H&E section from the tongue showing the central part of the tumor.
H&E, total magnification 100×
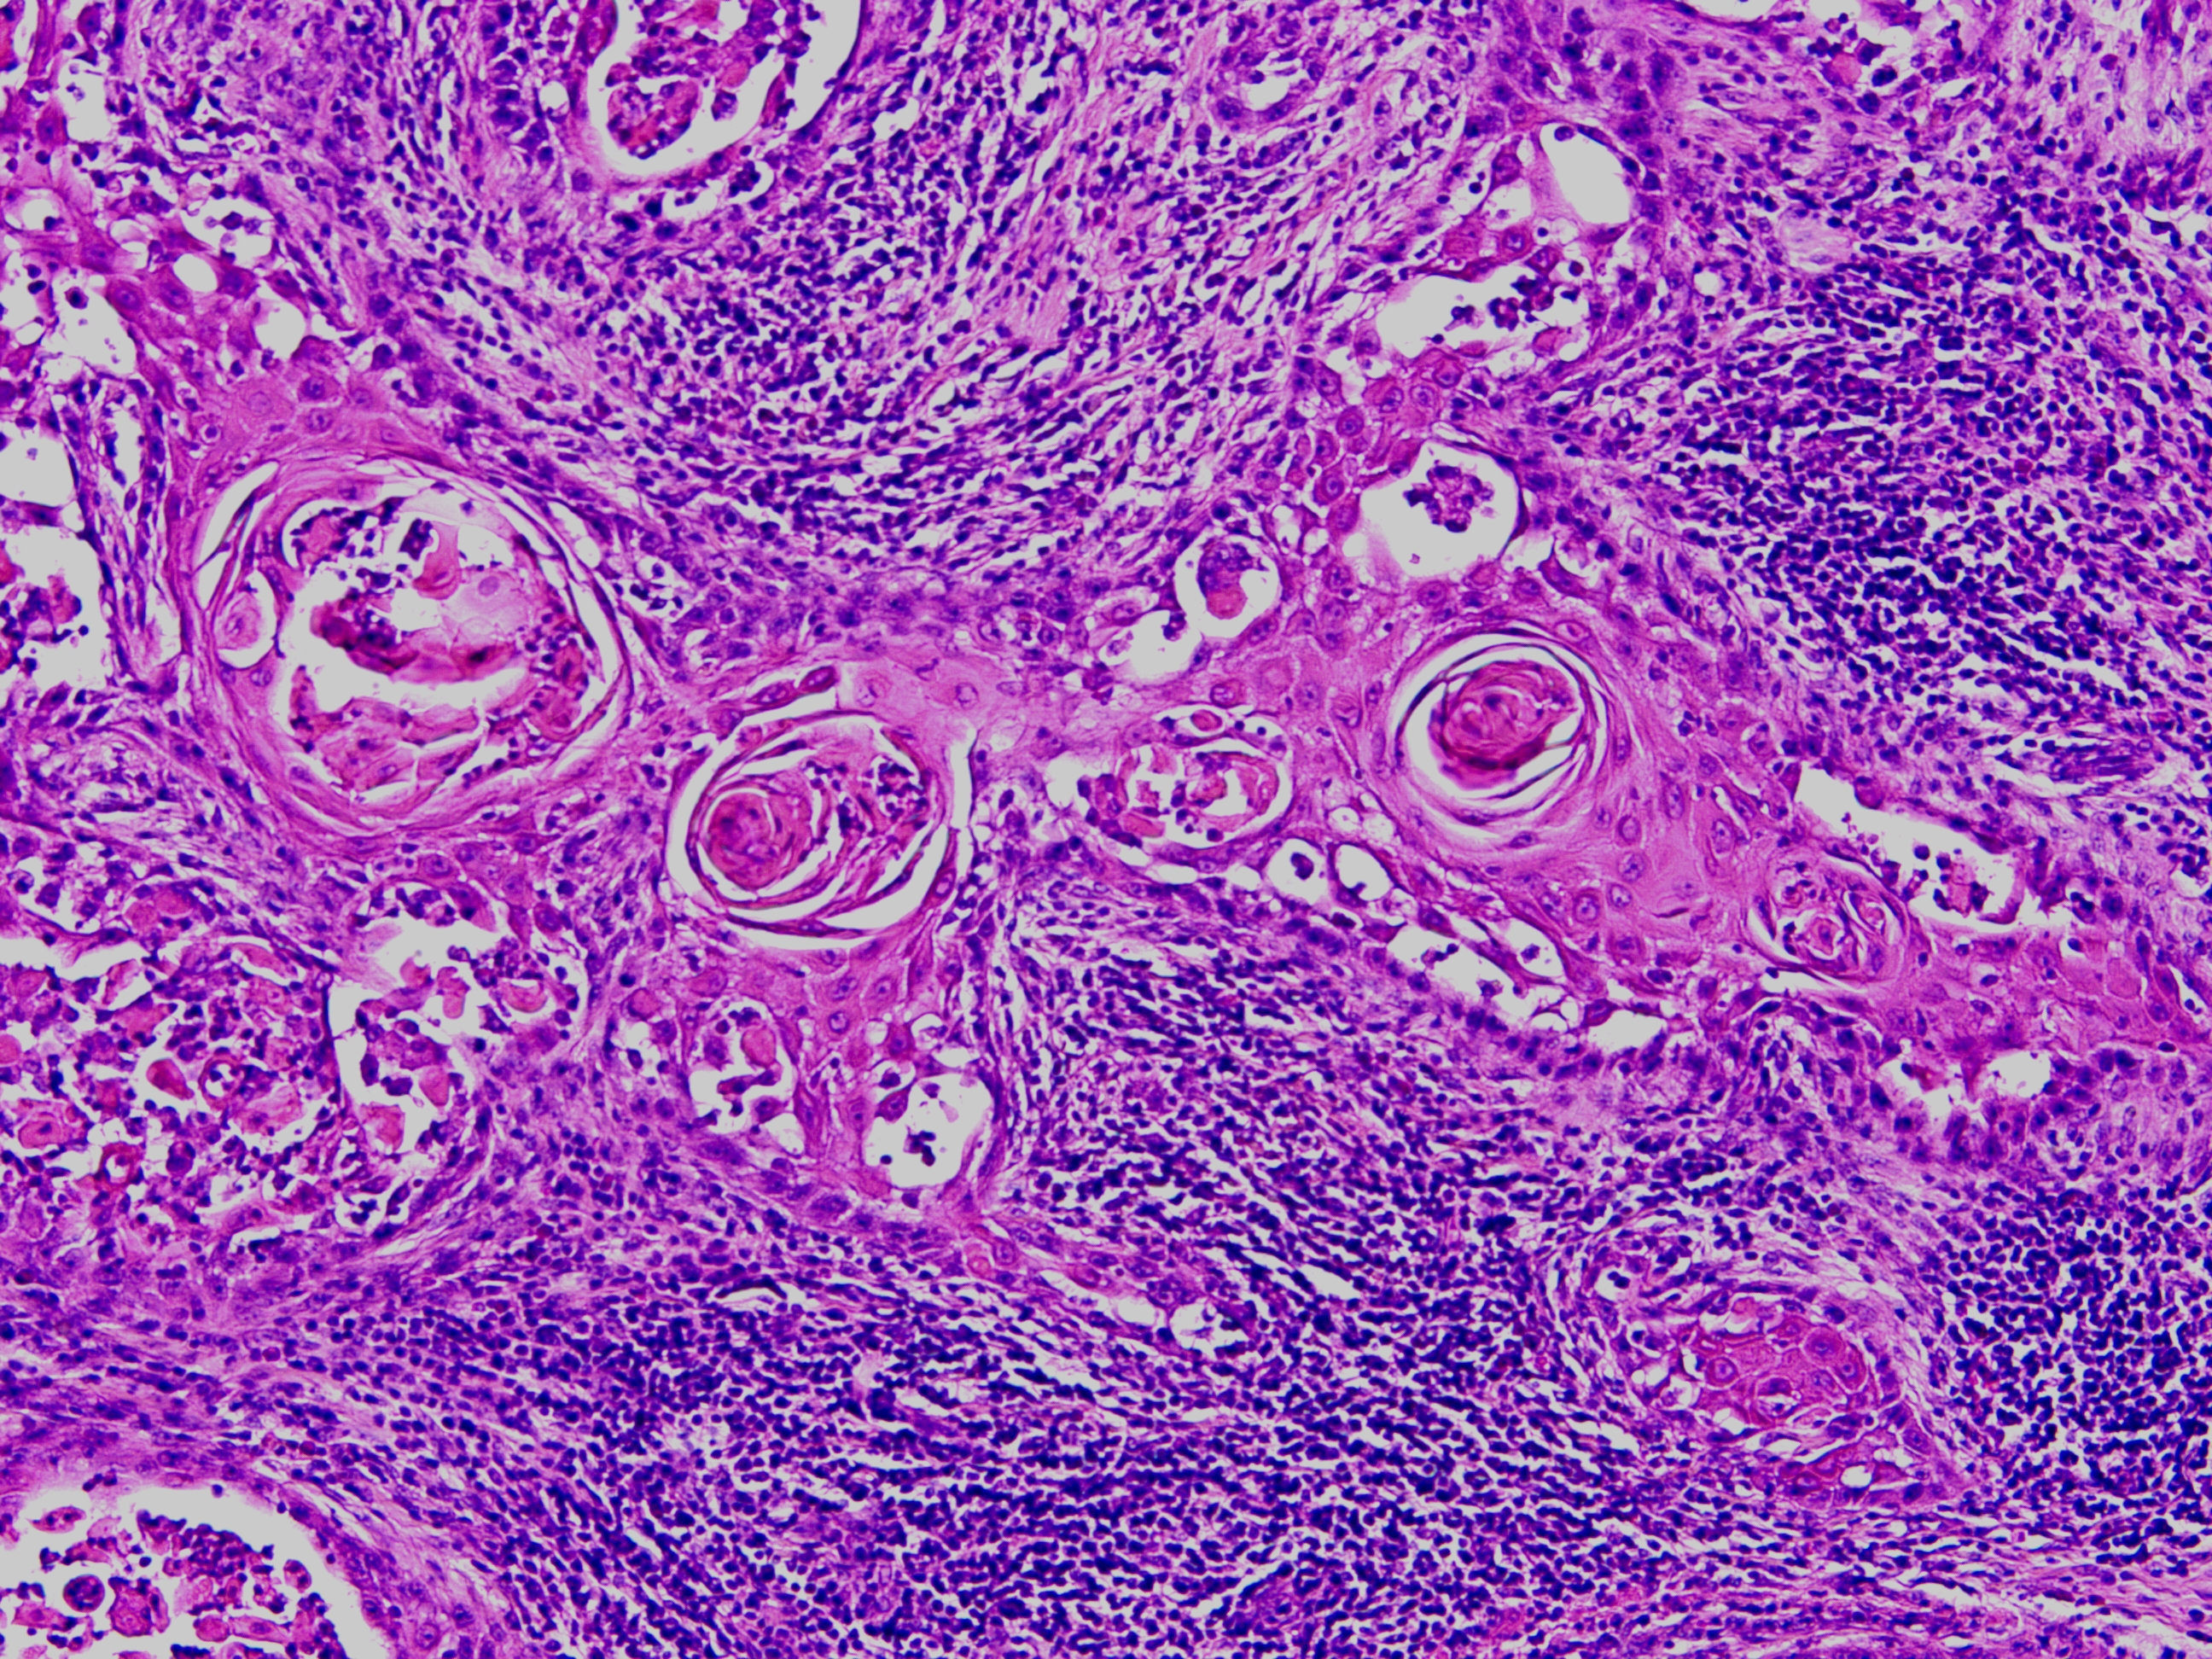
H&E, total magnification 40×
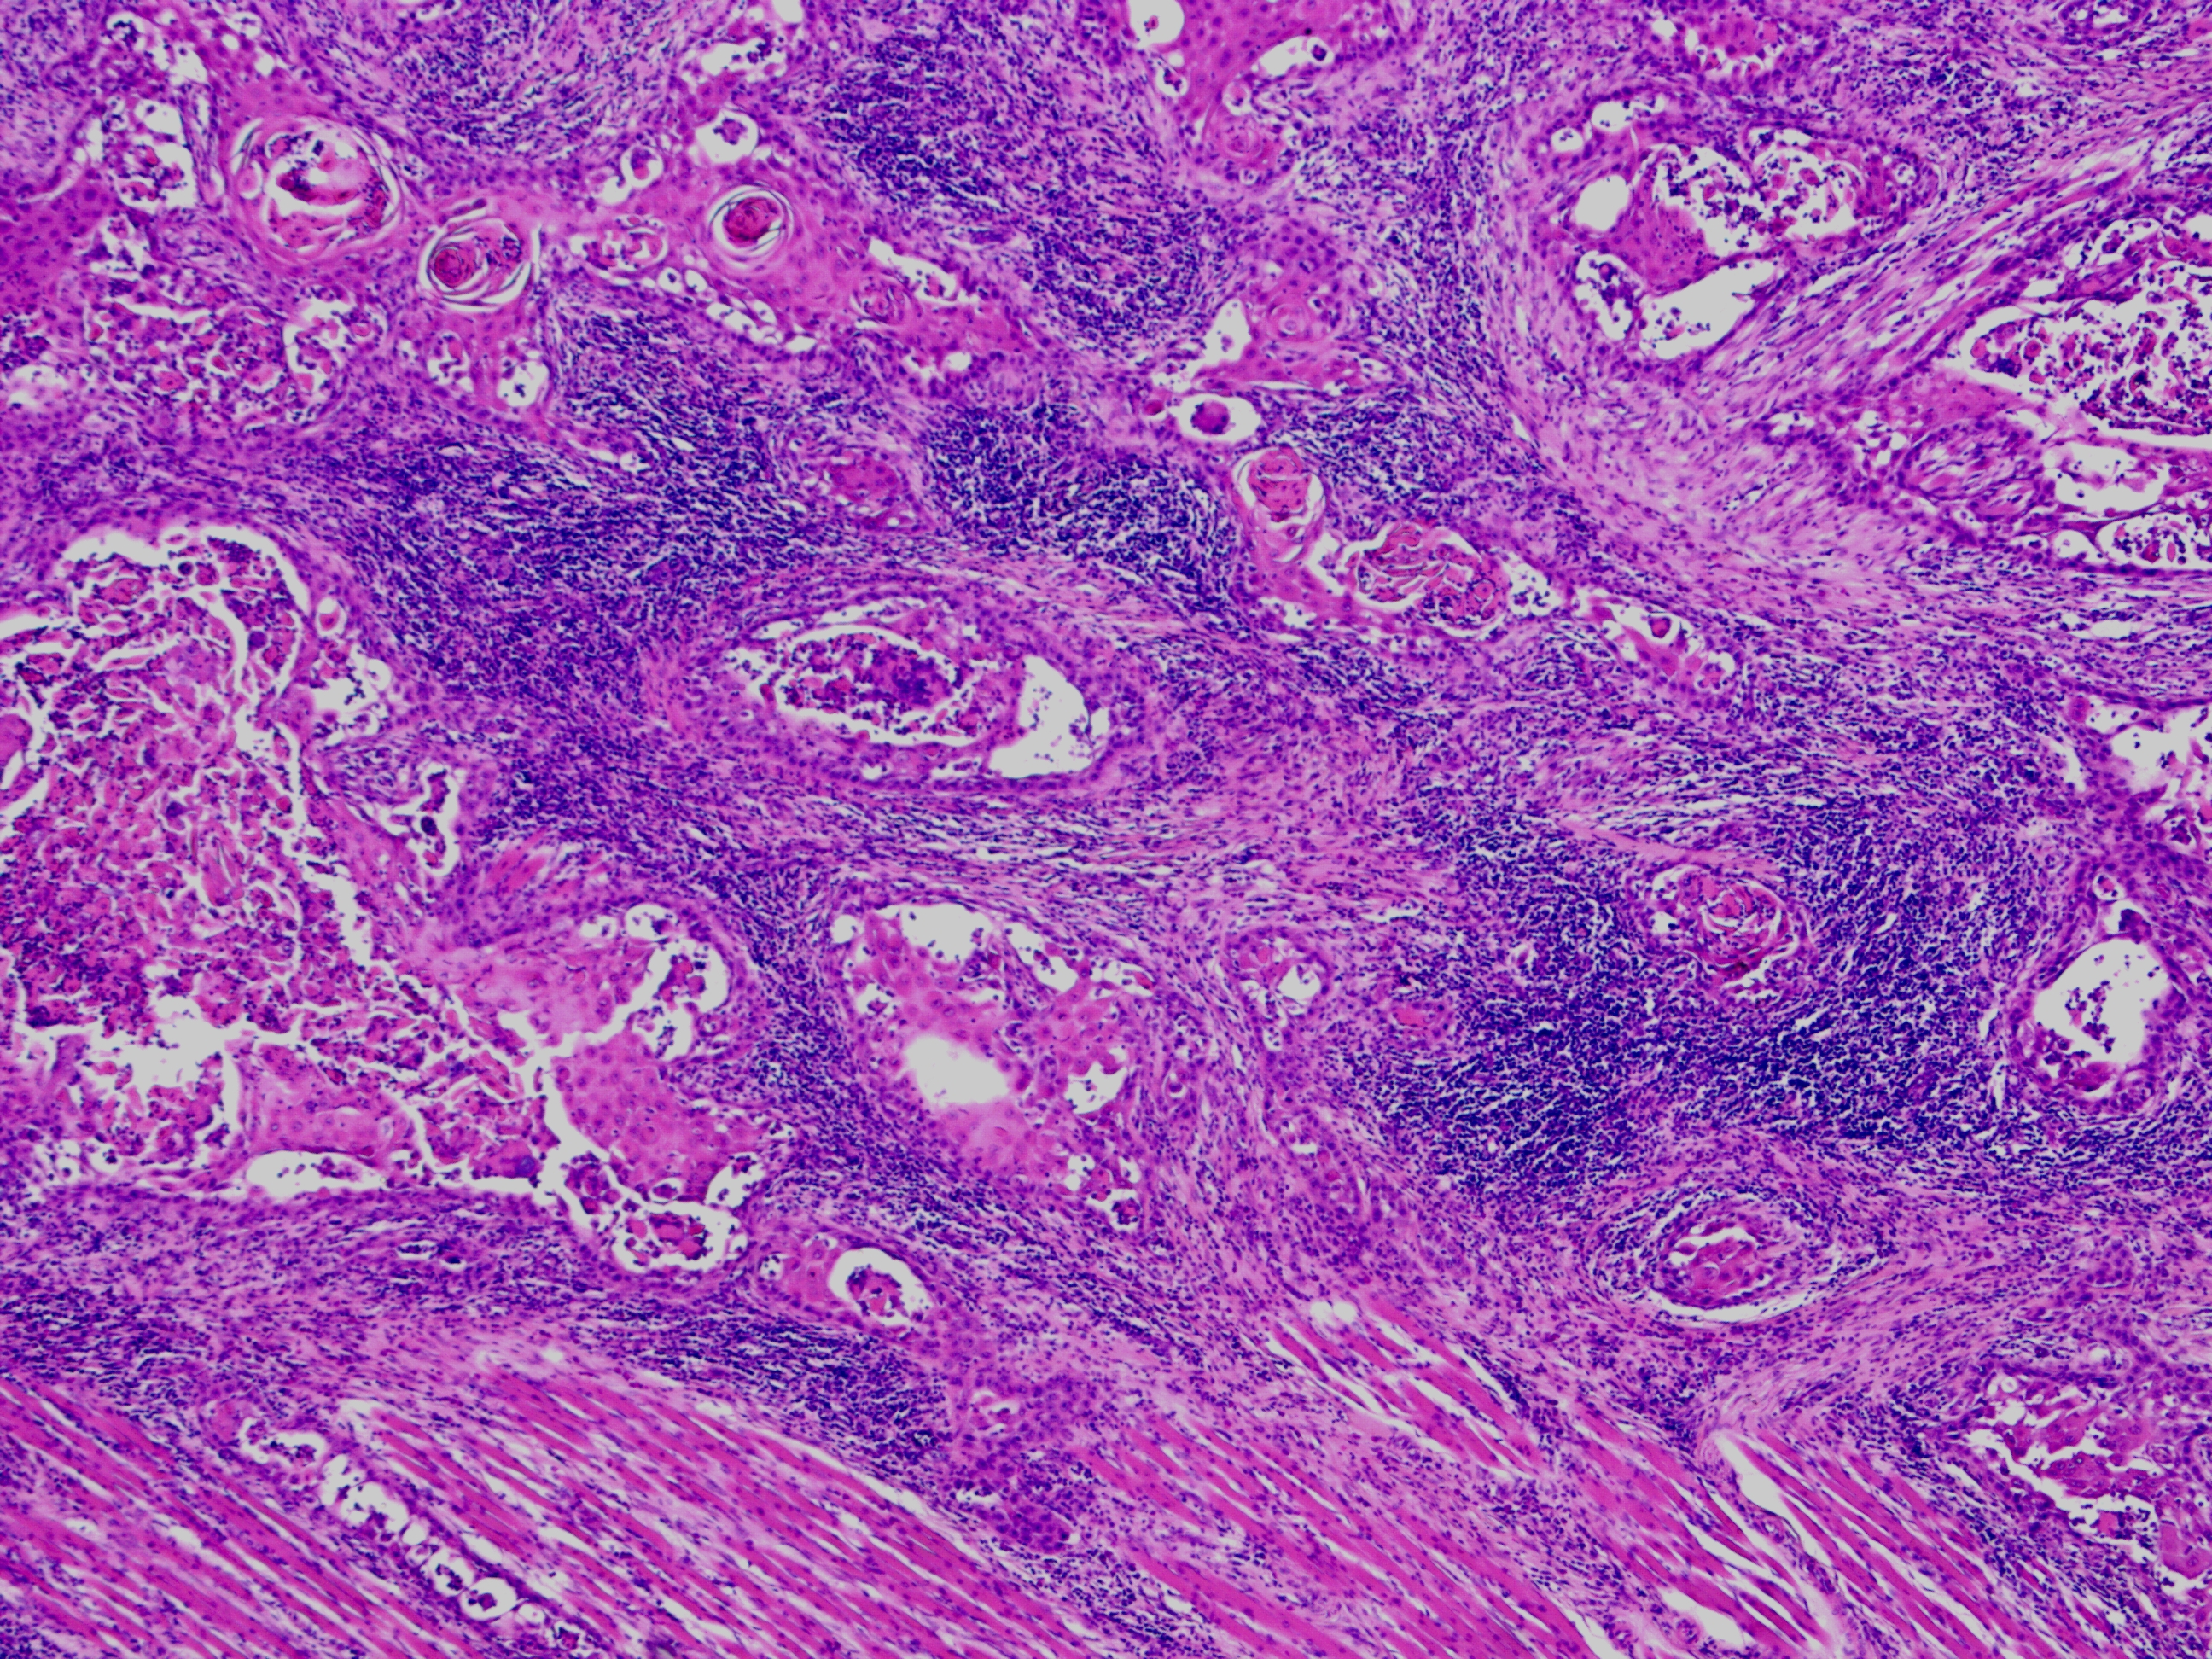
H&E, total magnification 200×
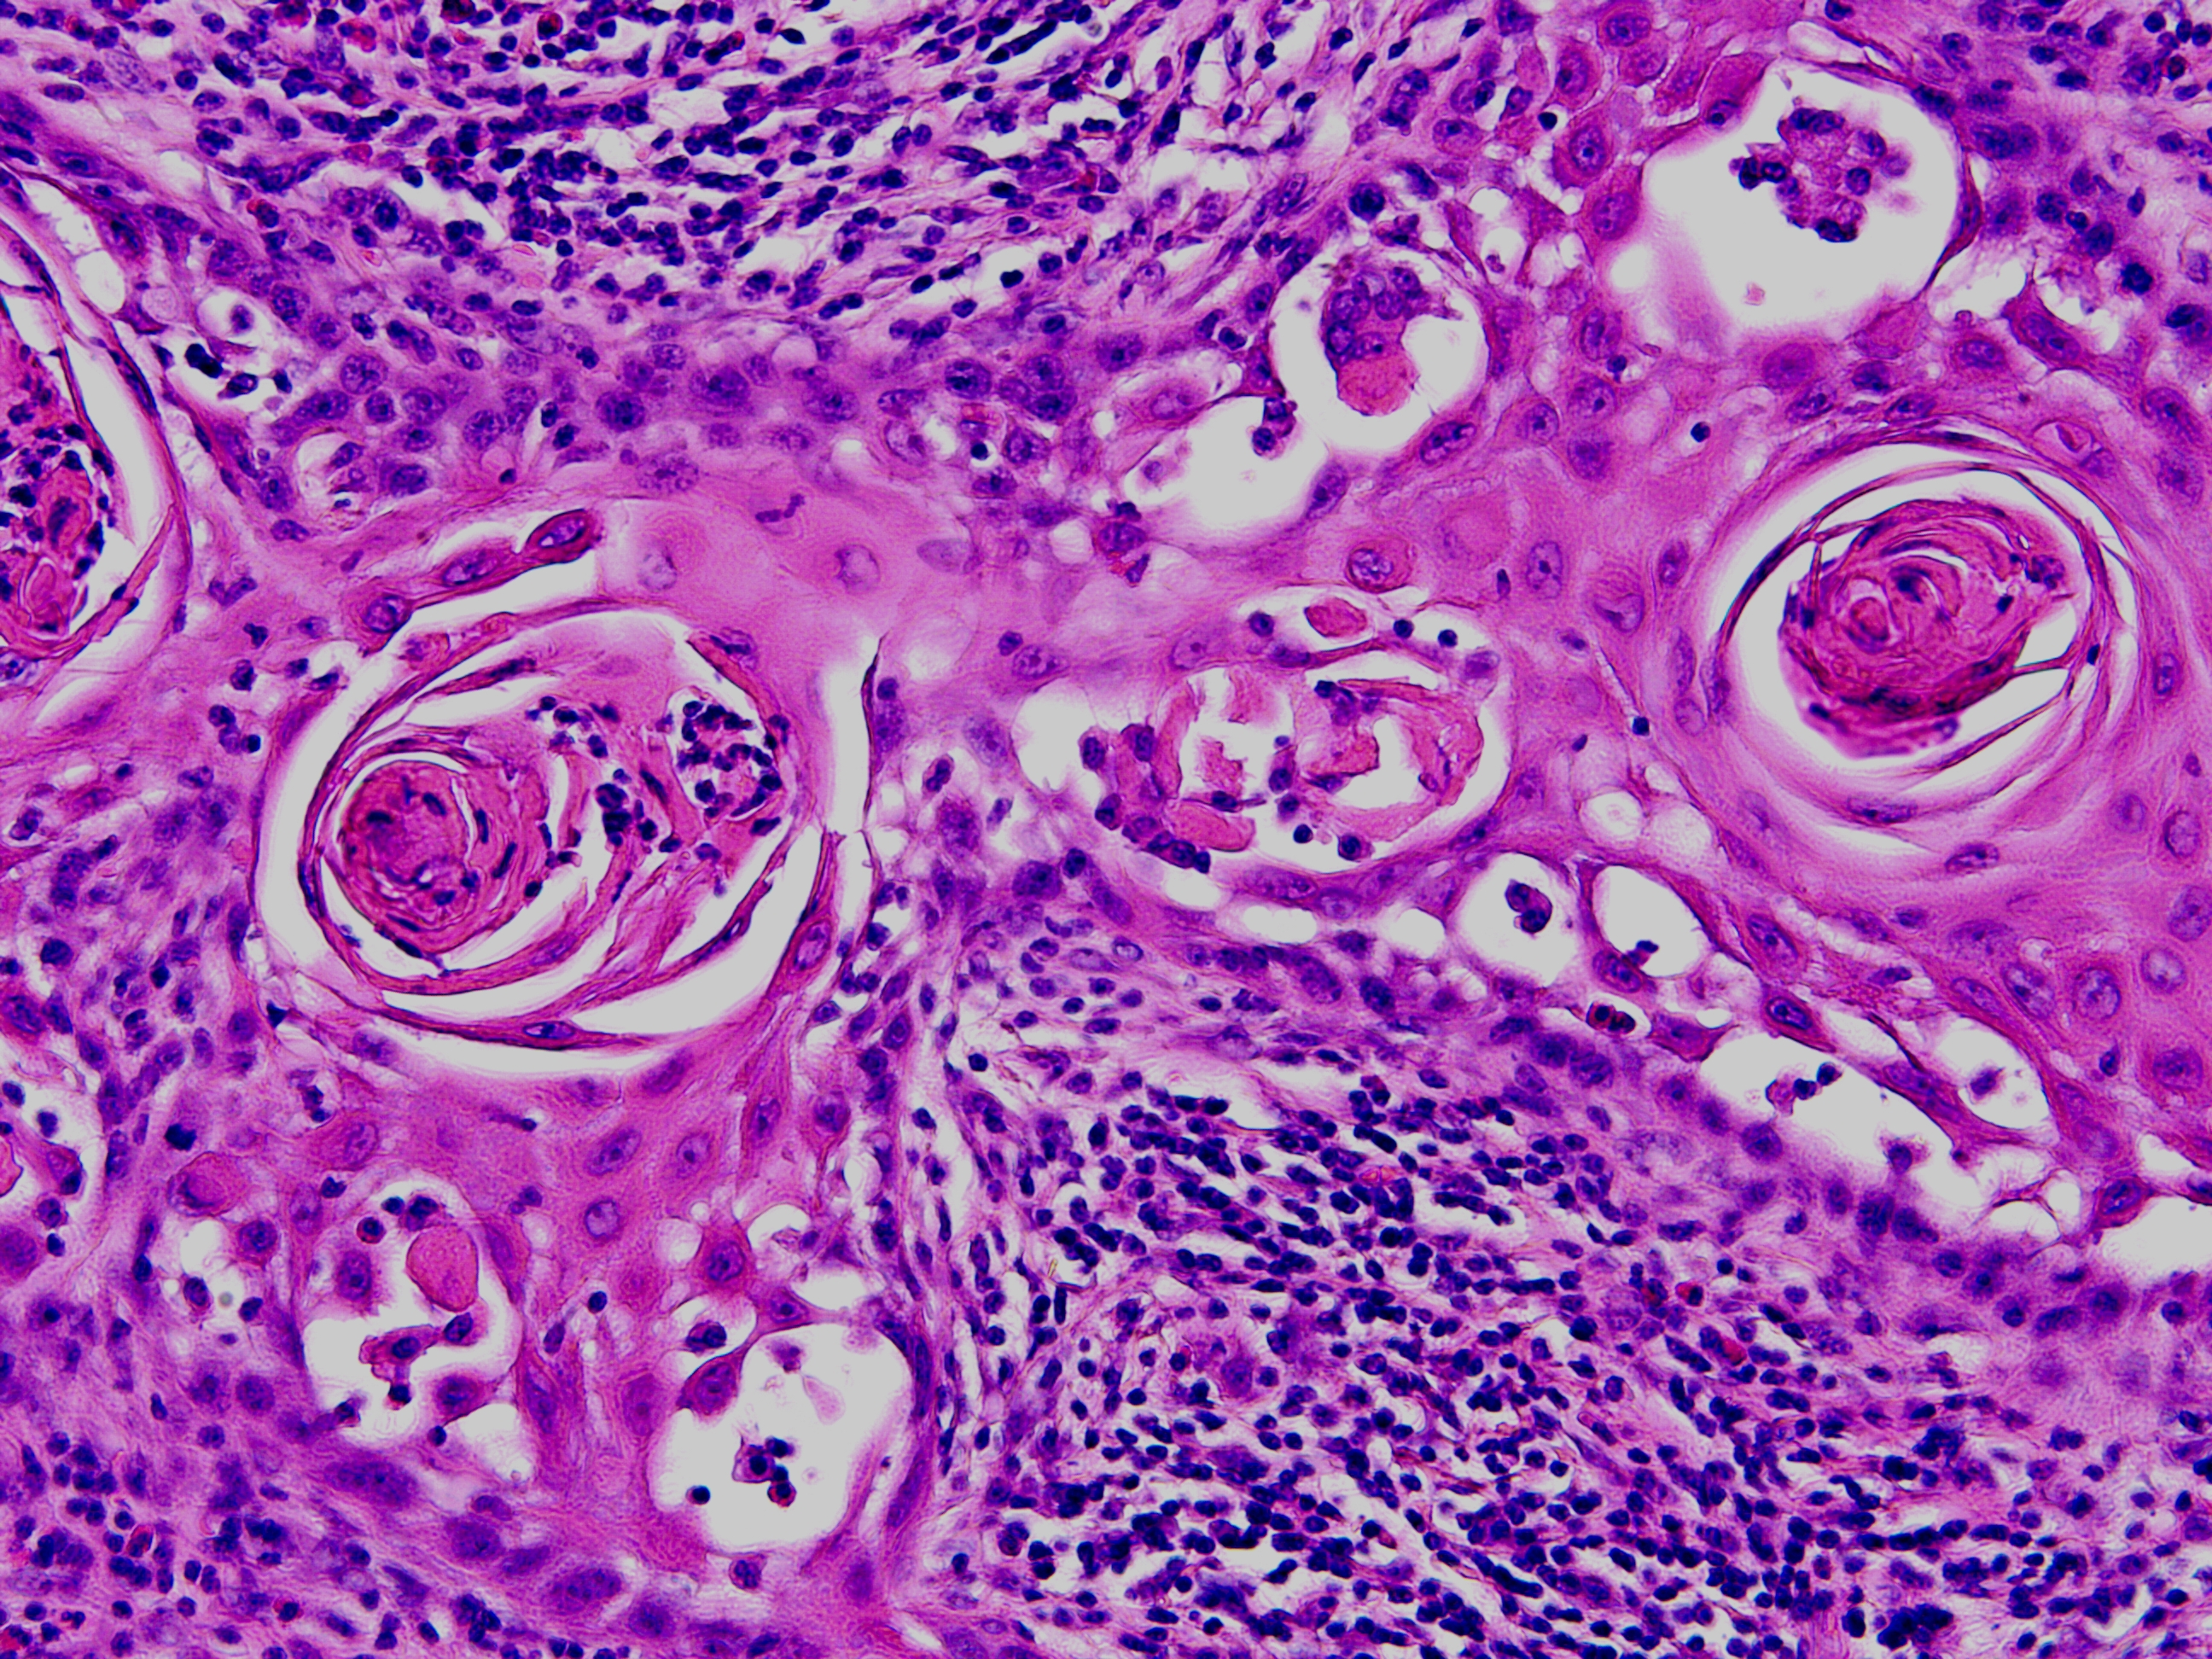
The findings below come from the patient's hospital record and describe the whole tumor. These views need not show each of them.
The tumor was diagnosed as oral squamous cell carcinoma, well differentiated. The patient's record lists lymph node metastasis. There is no record of perineural invasion or vascular invasion. The record gives the surgical margin as clear of tumor.